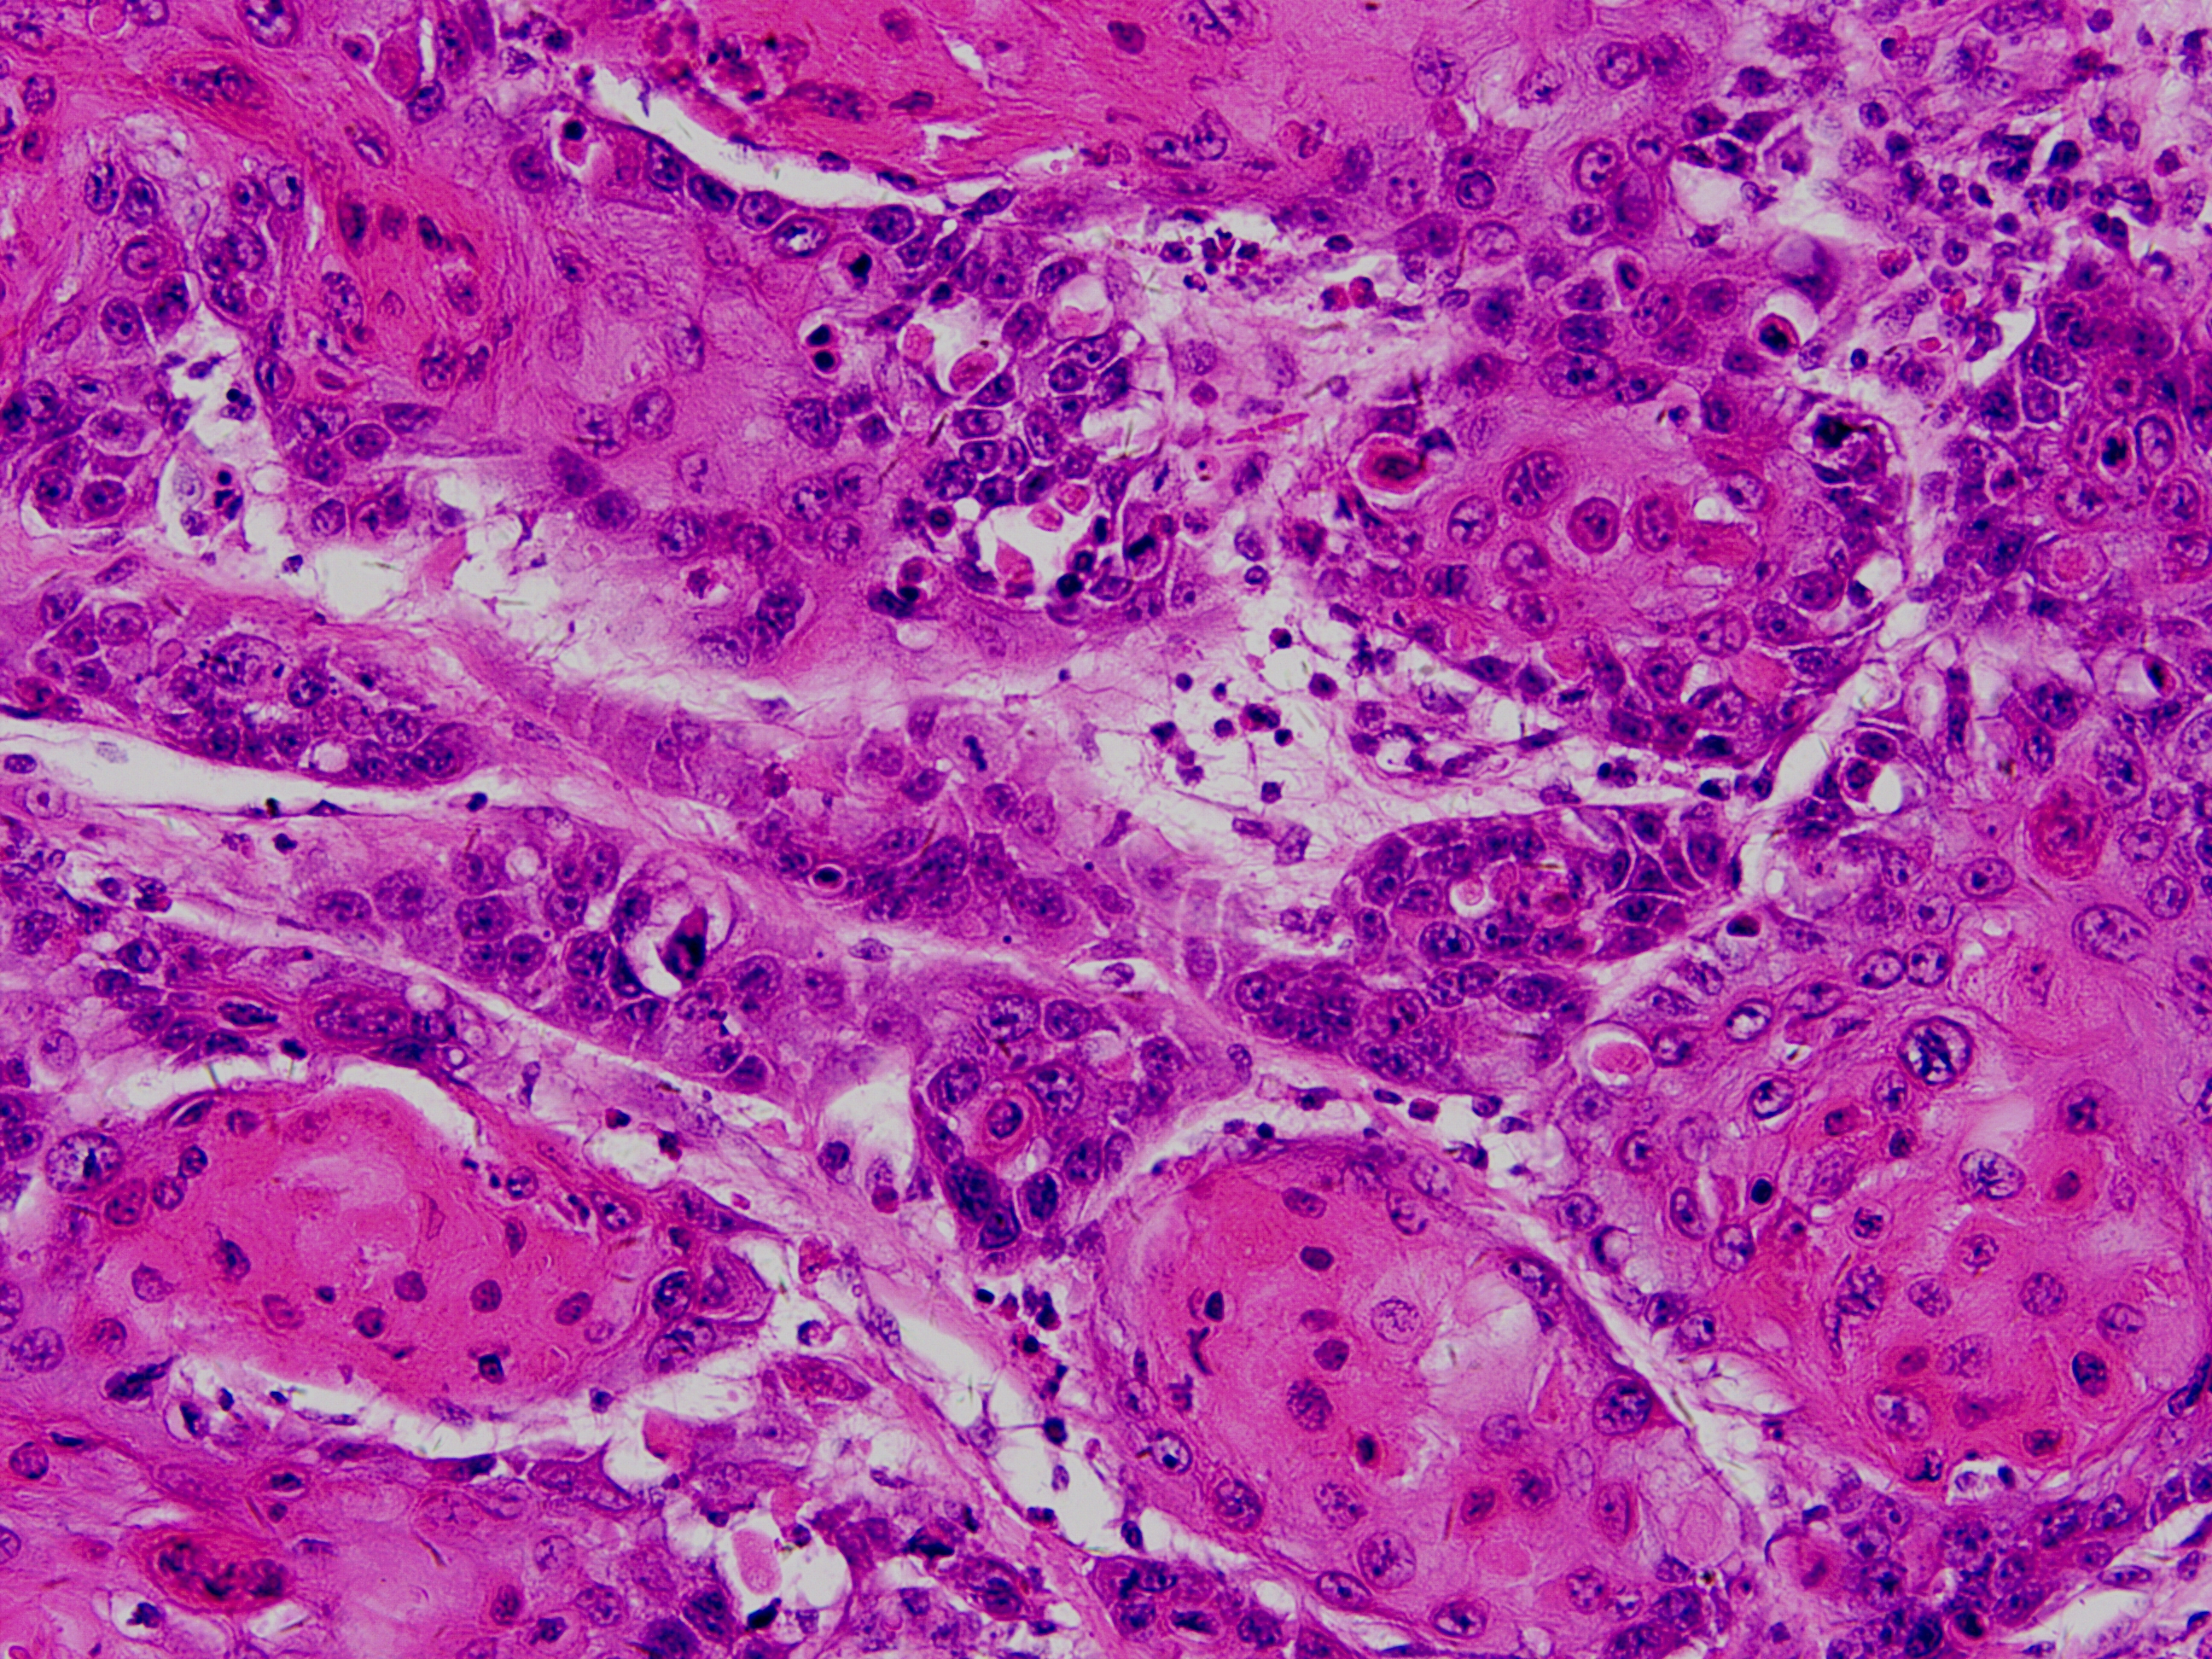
Above: 20x objective.
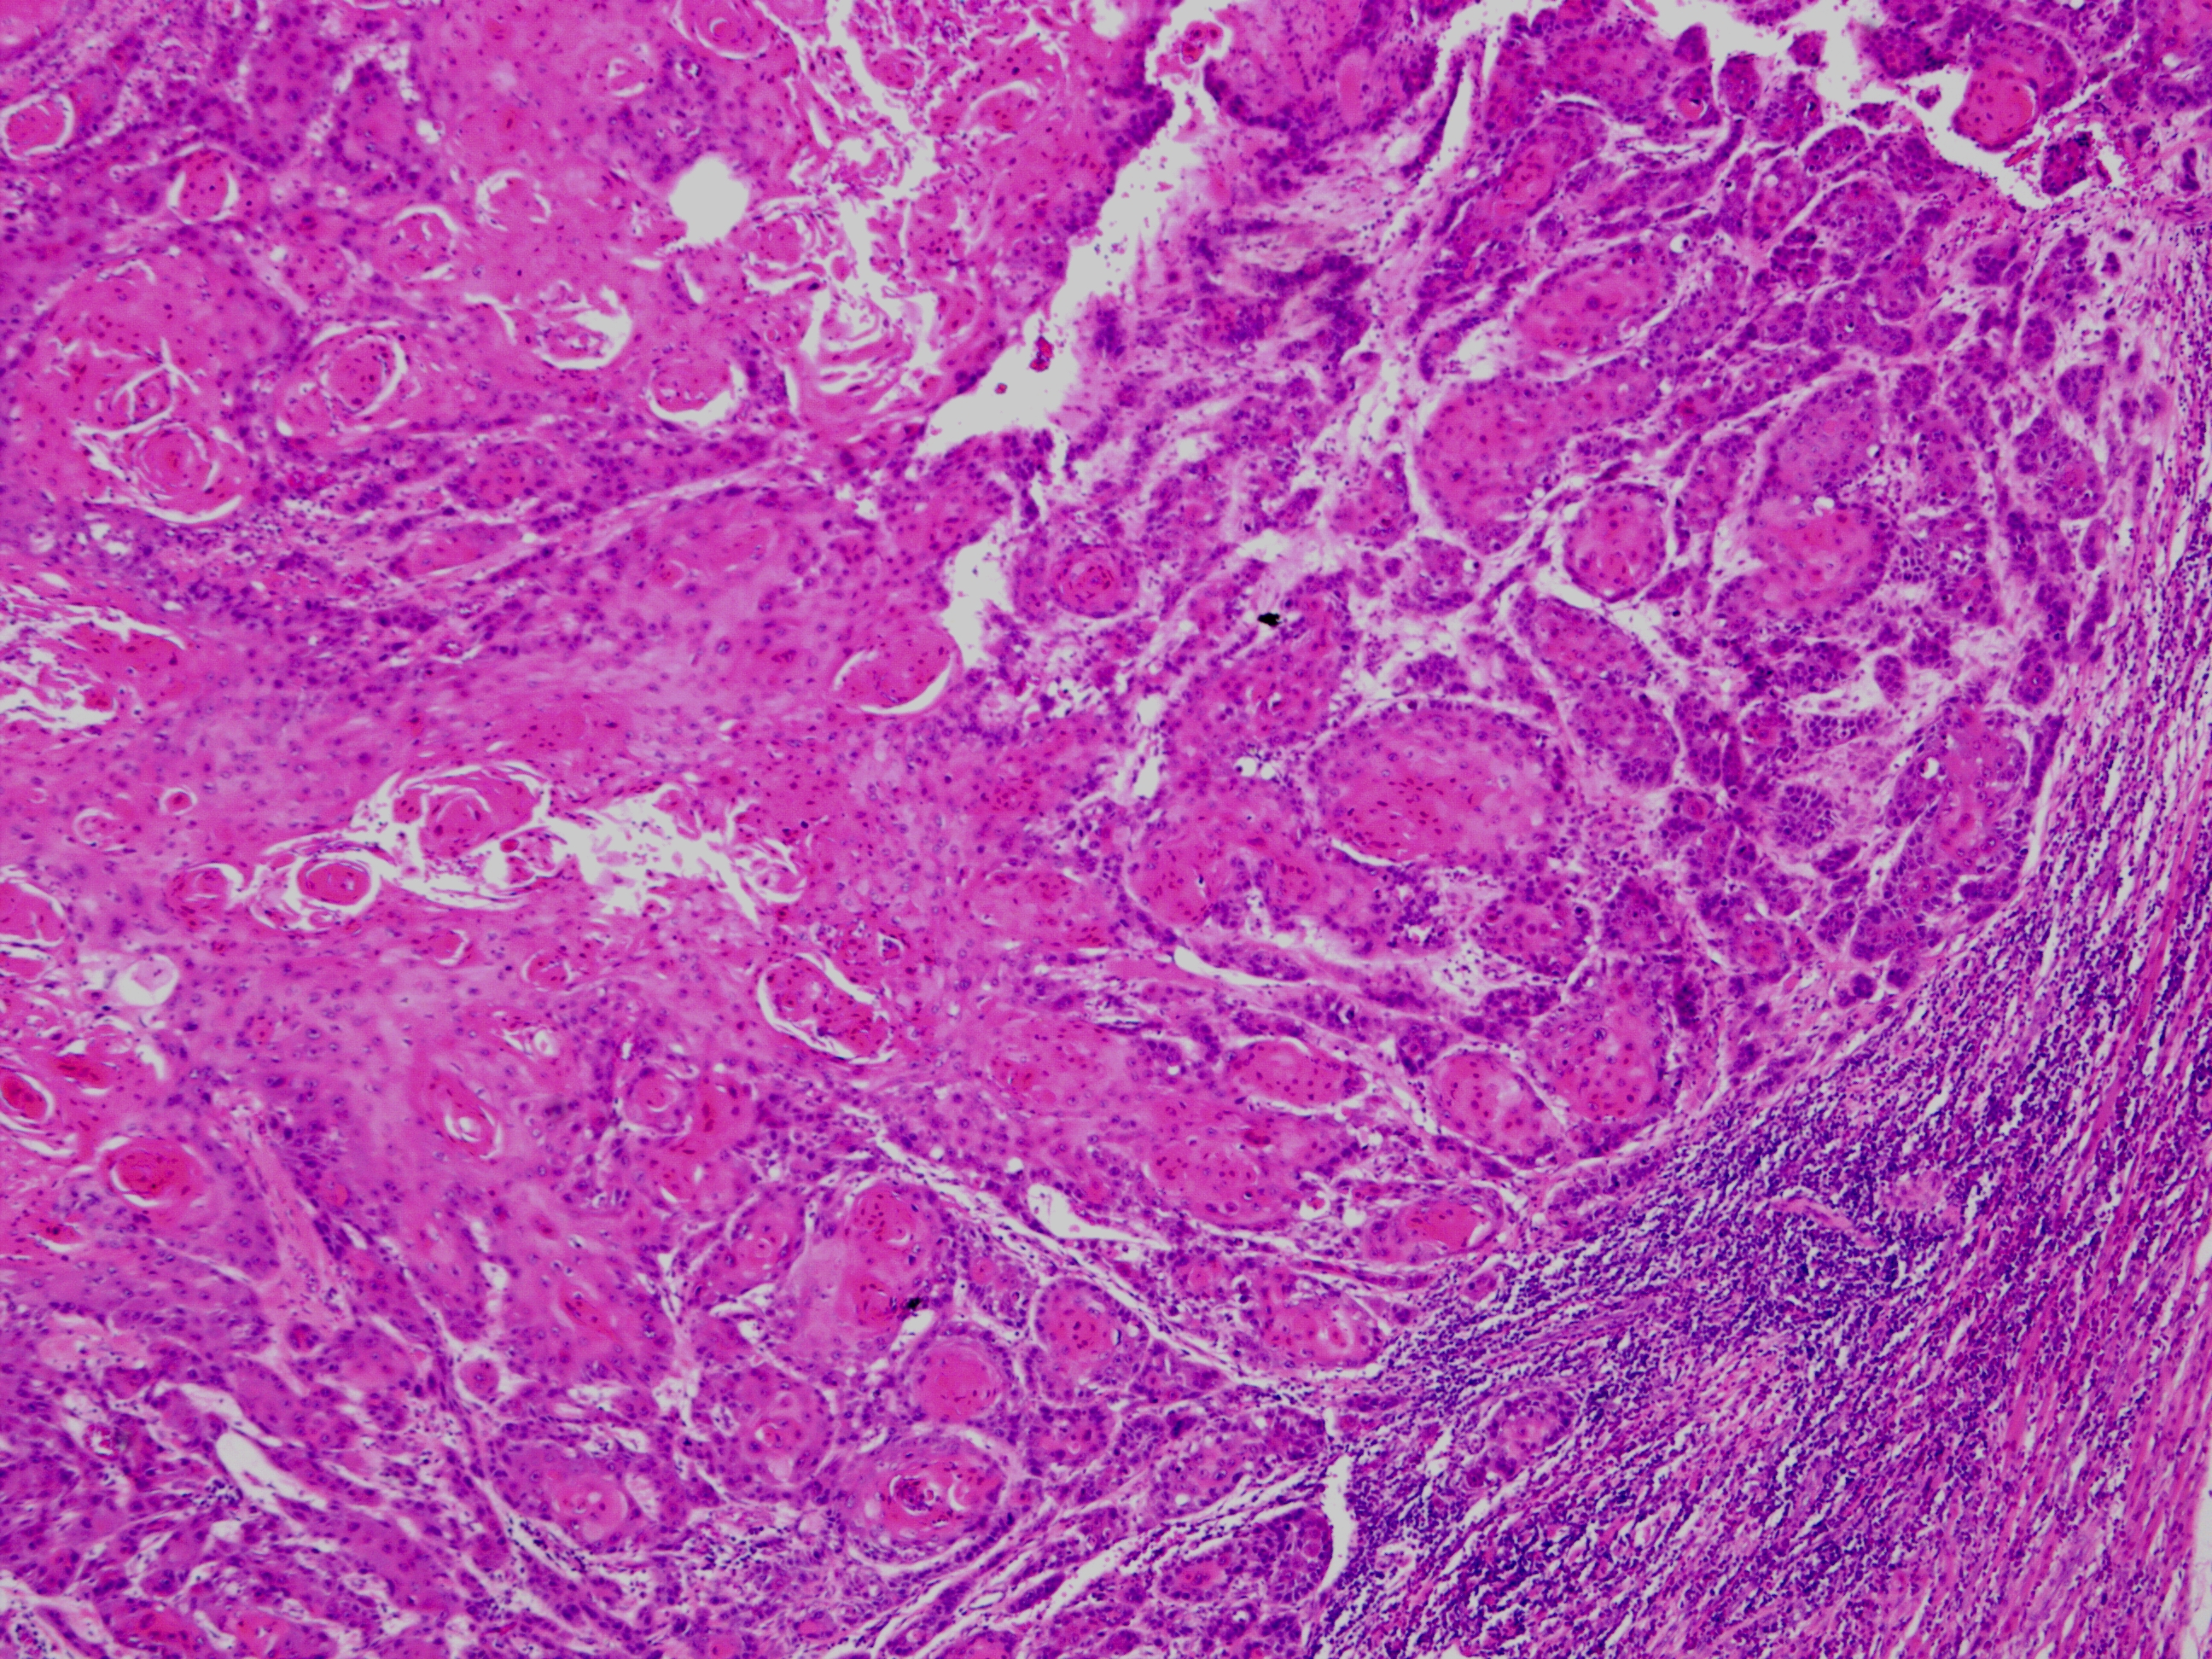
Above: 4x objective.
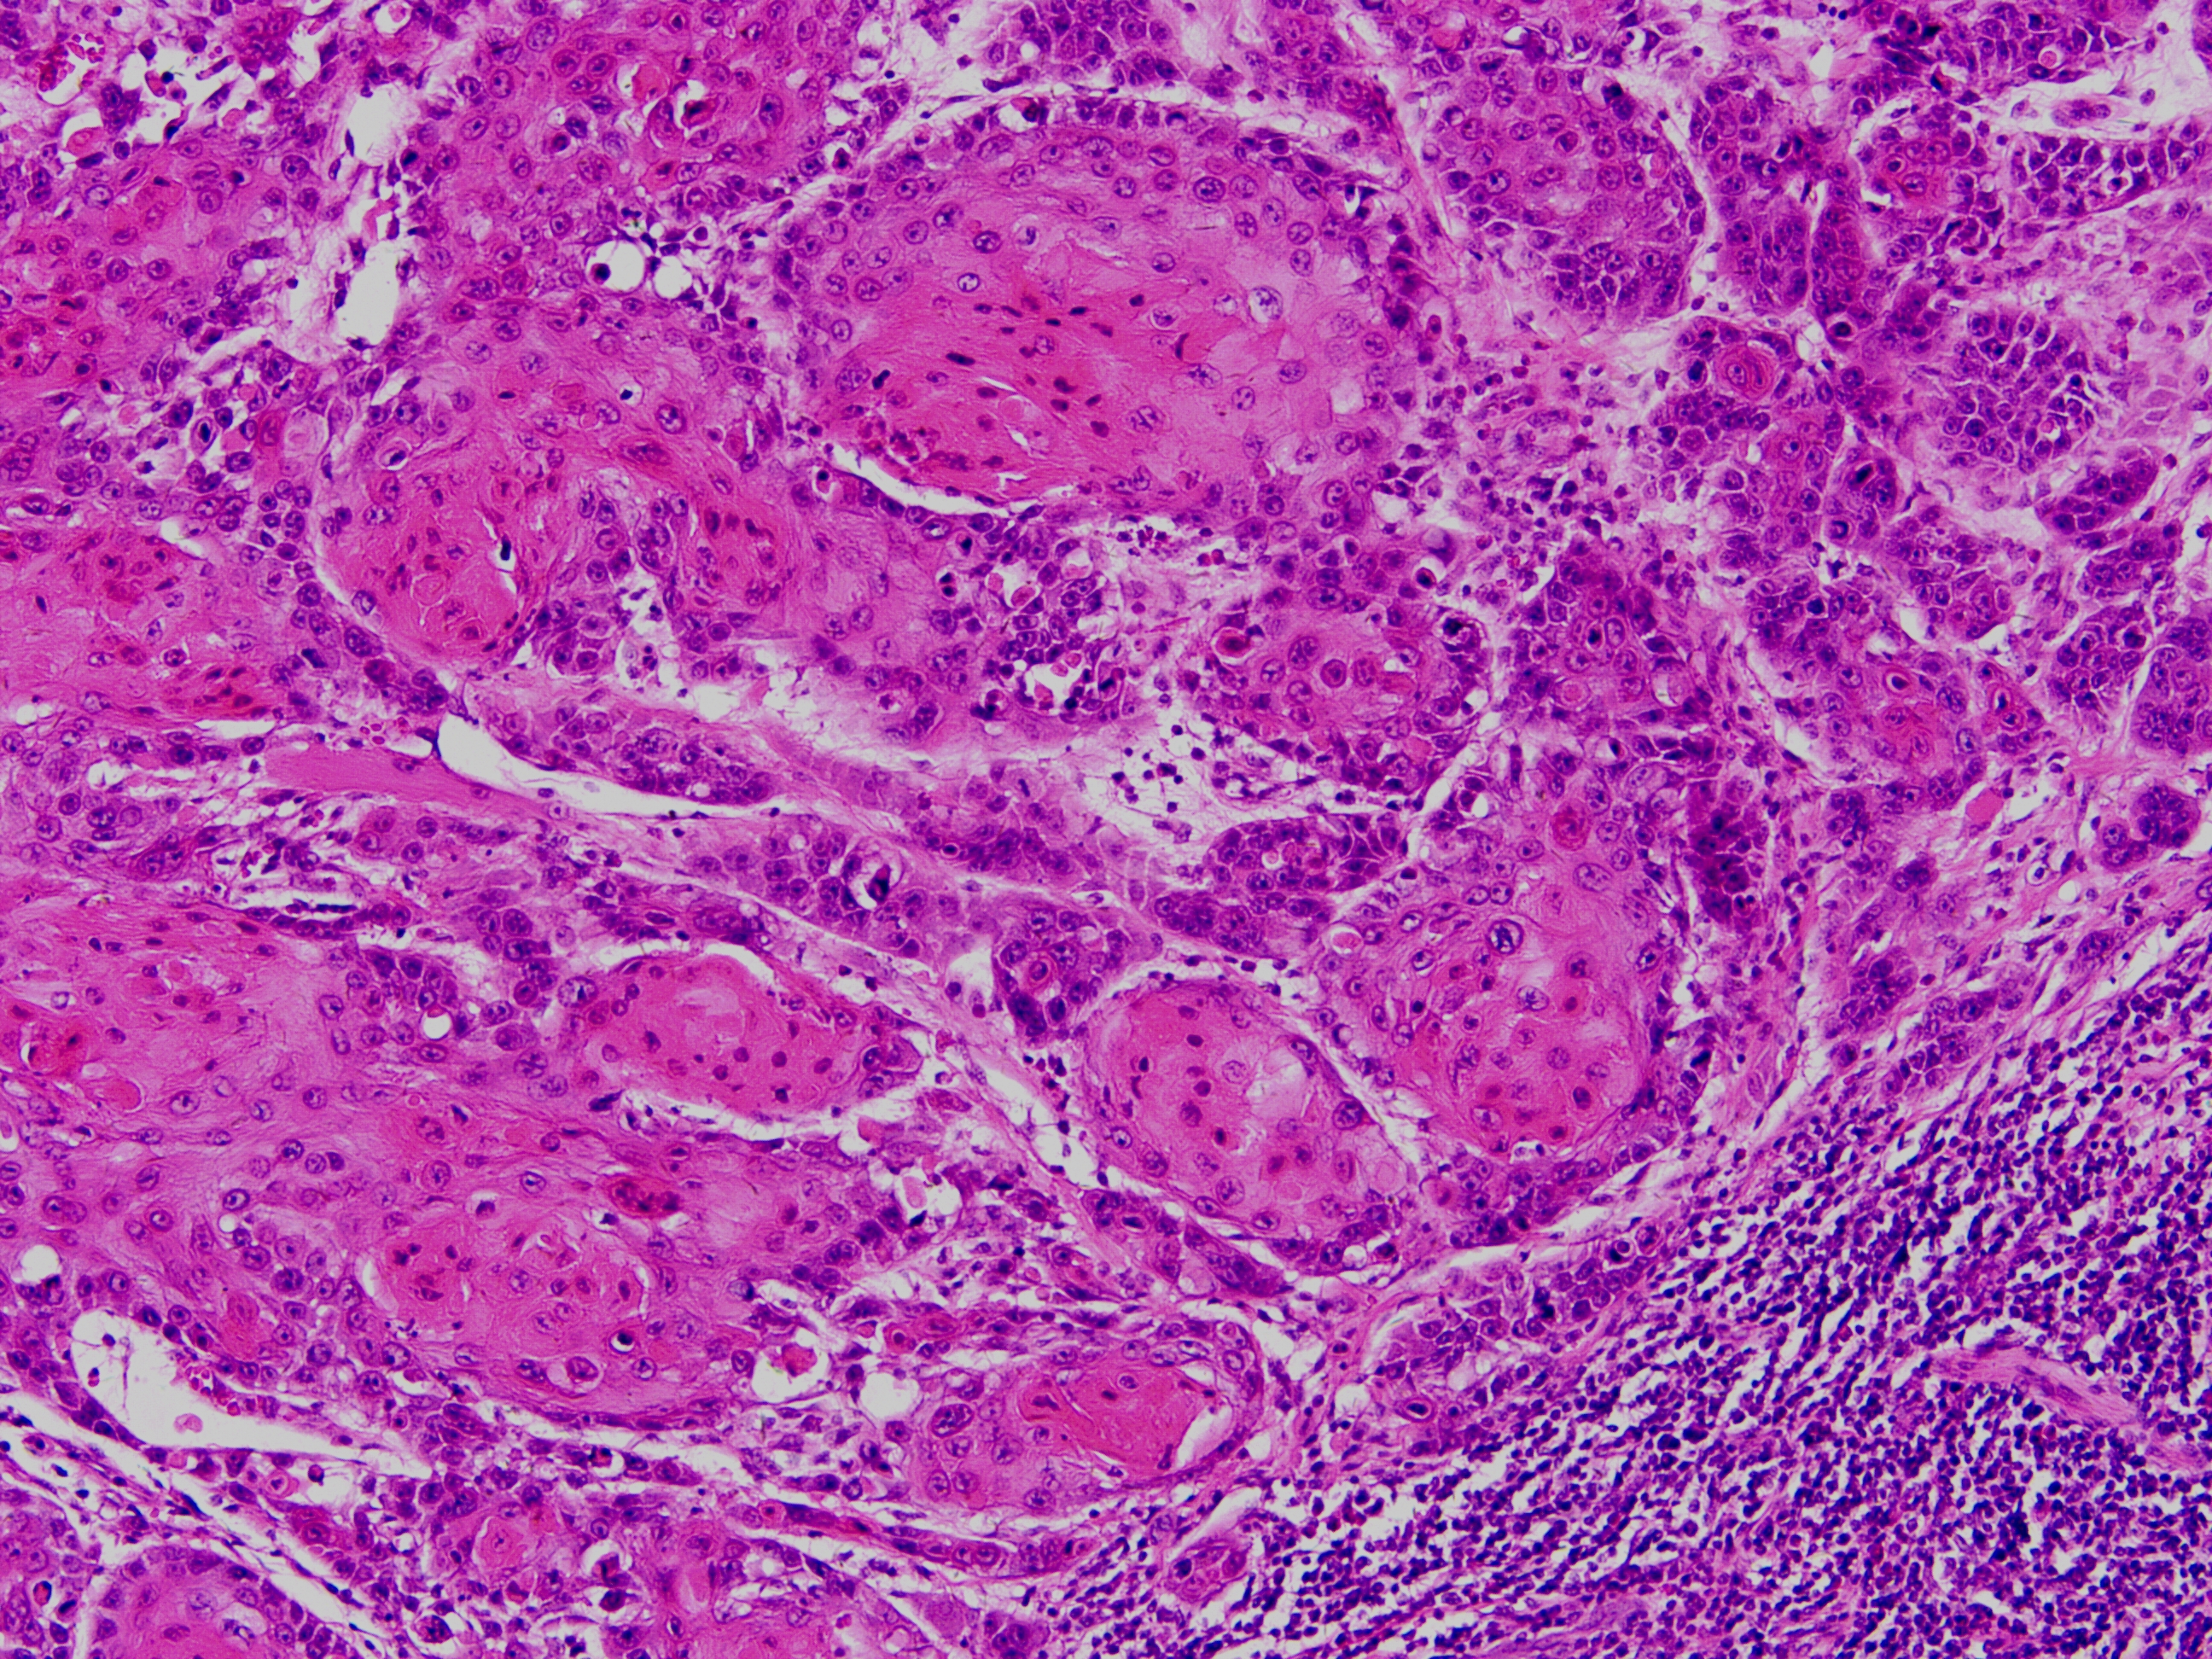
Above: 10x objective.
Light microscopy, hematoxylin and eosin stain, tissue from the oropharynx or palate. In view is the central part of the tumor.
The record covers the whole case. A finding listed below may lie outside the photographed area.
Pathology gave a diagnosis of squamous cell carcinoma, moderately differentiated. No evidence of intravascular tumor emboli, perineural invasion or metastasis to head and neck lymph nodes is recorded. The surgical margin was recorded as clear of tumor.